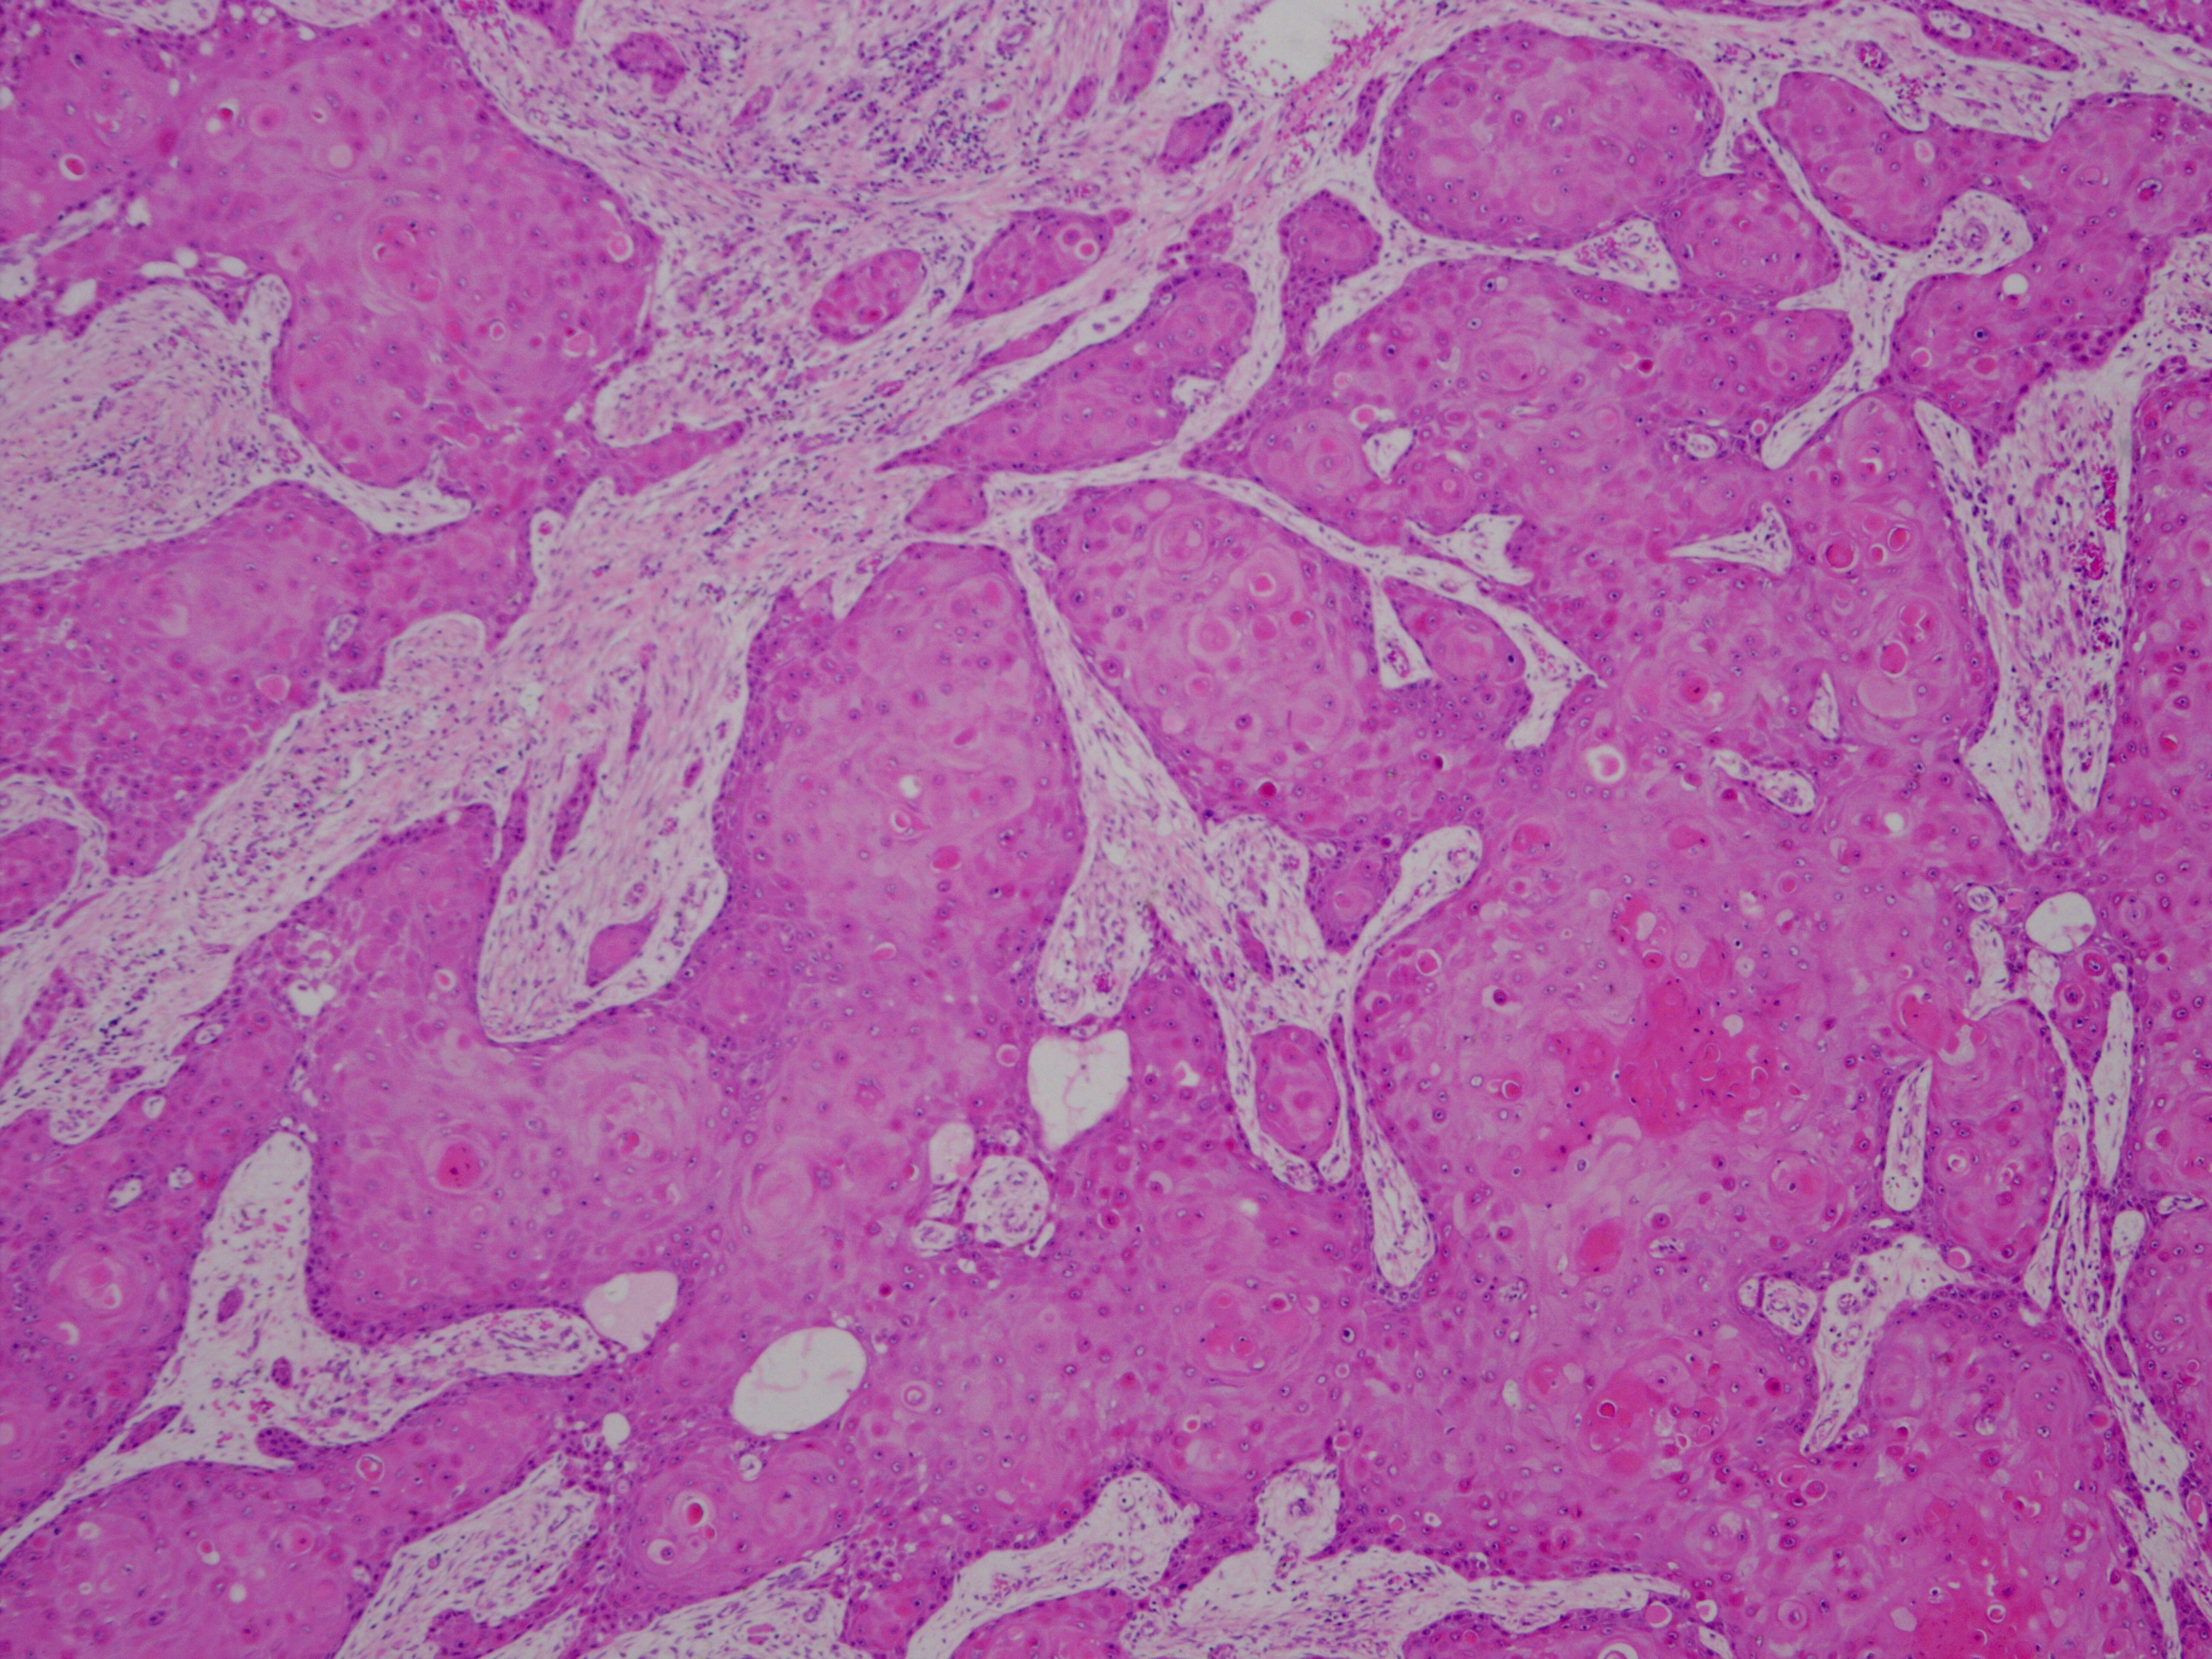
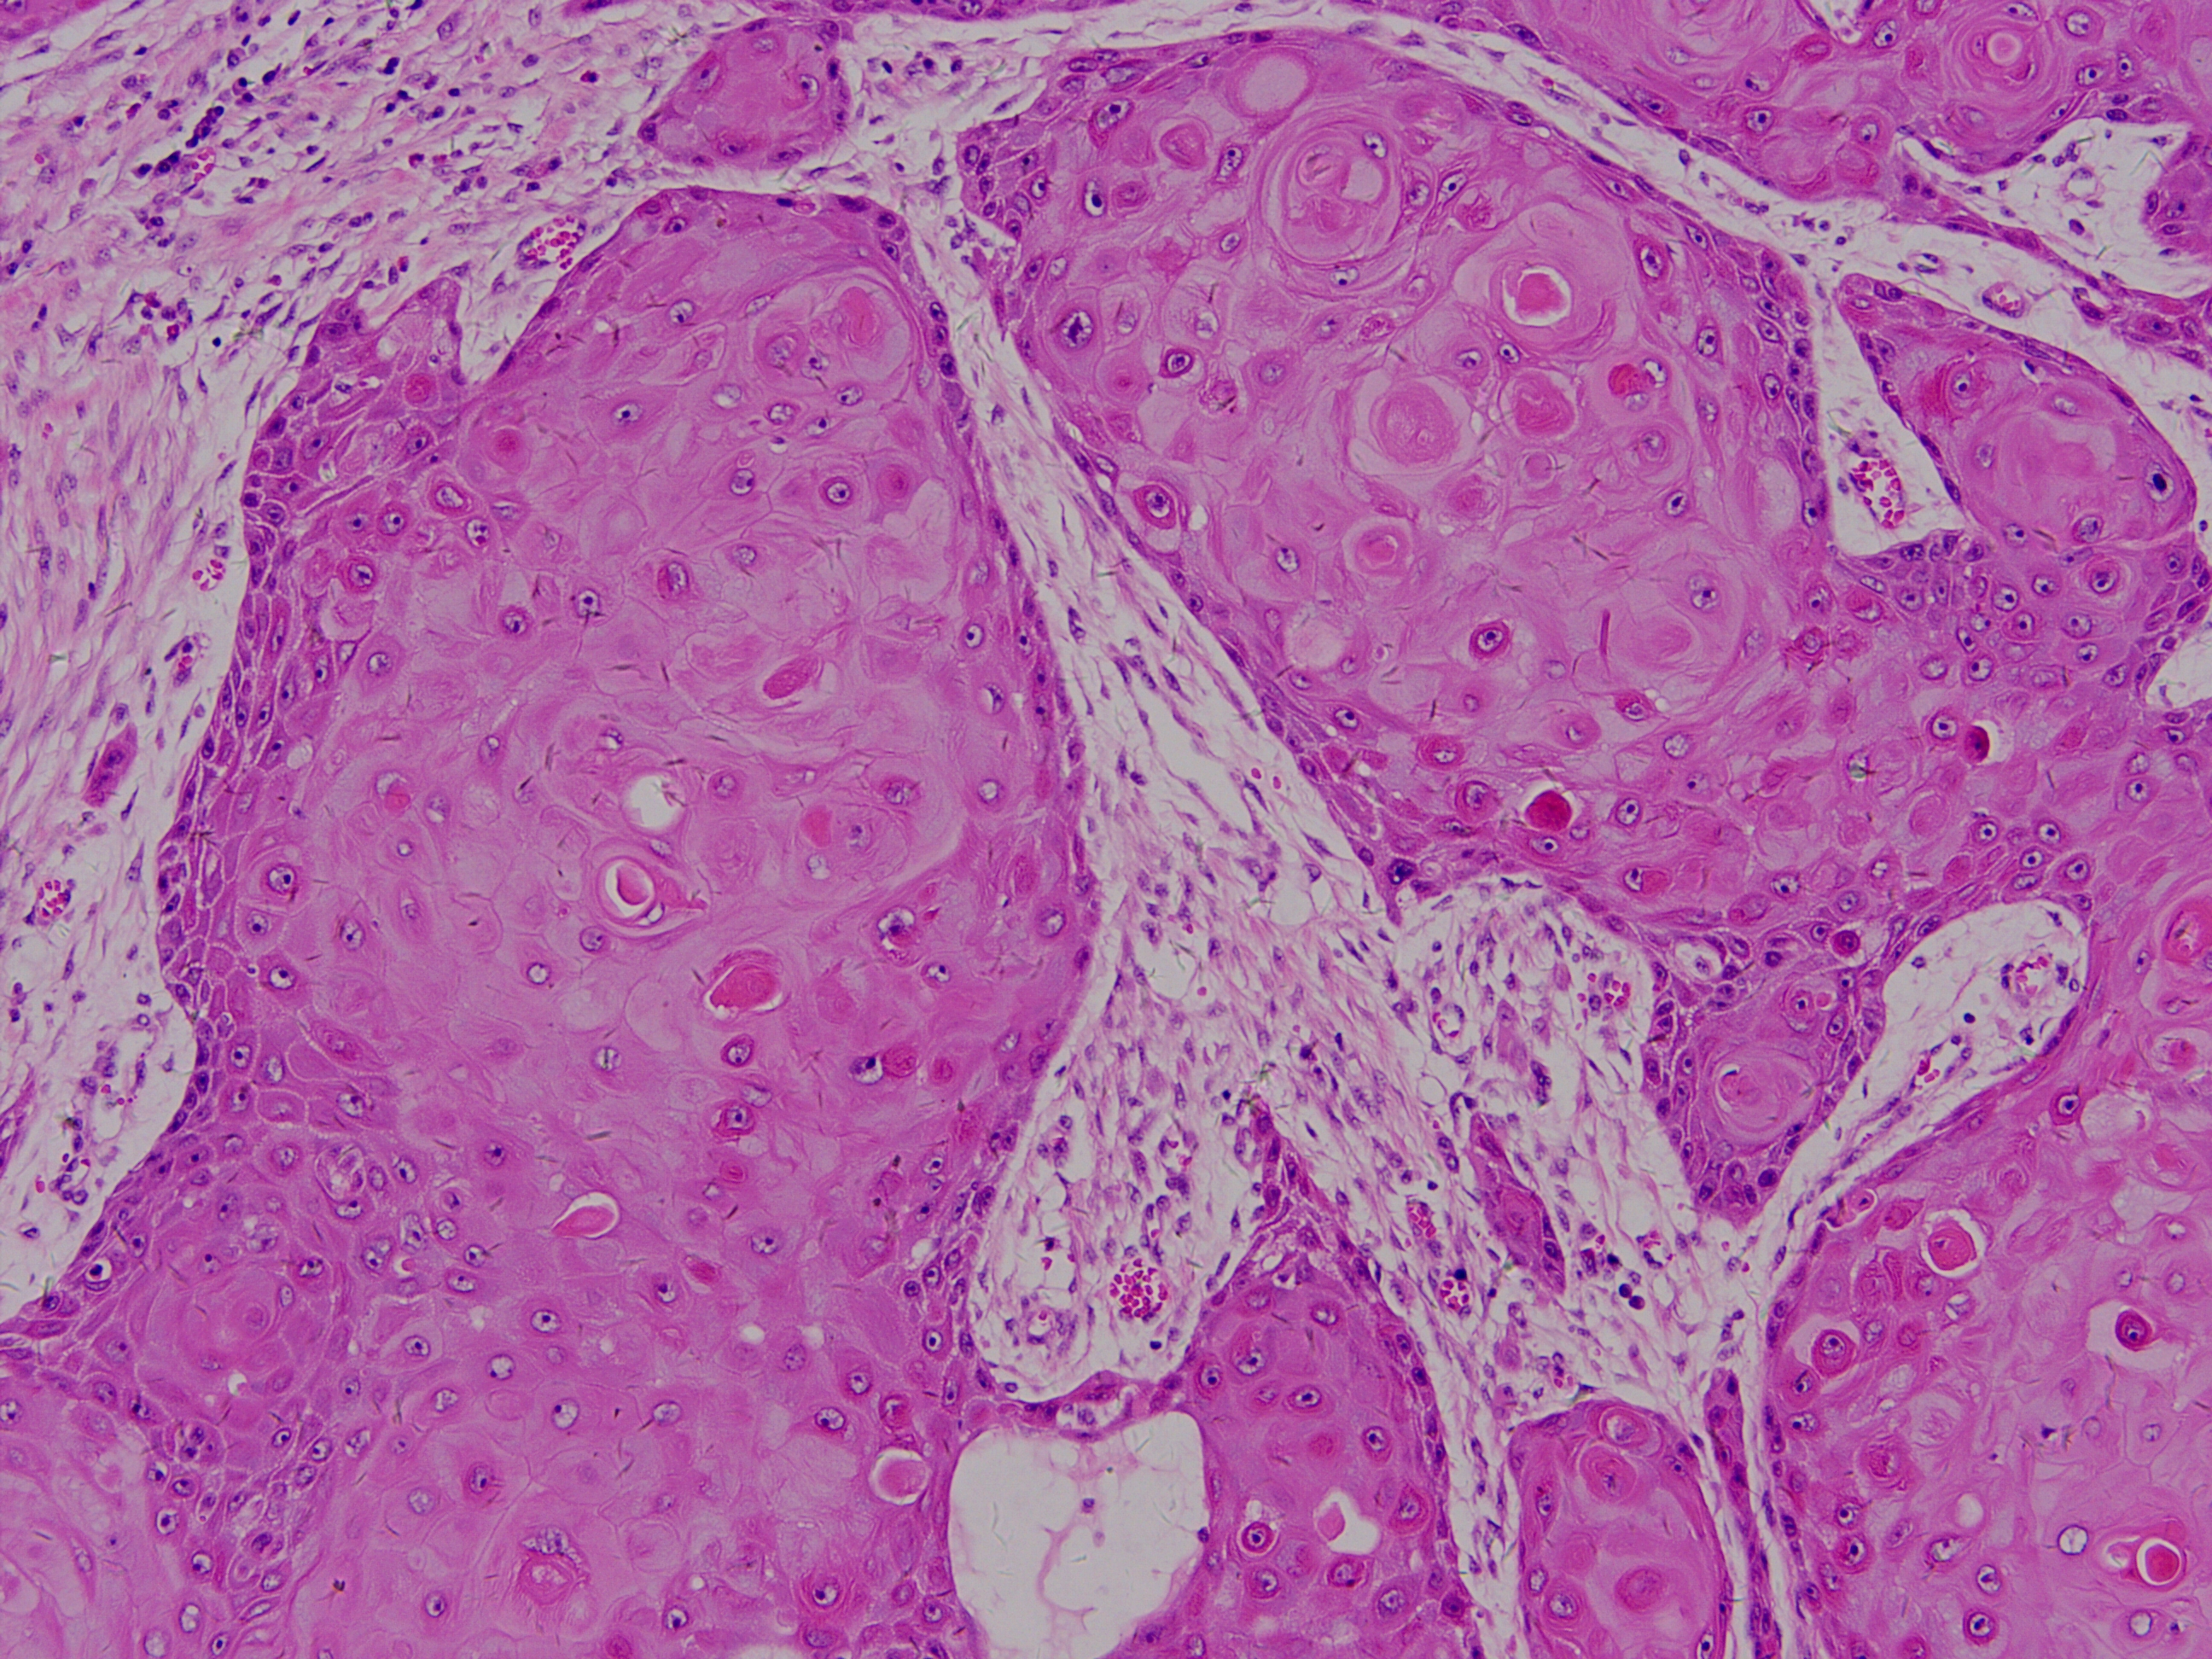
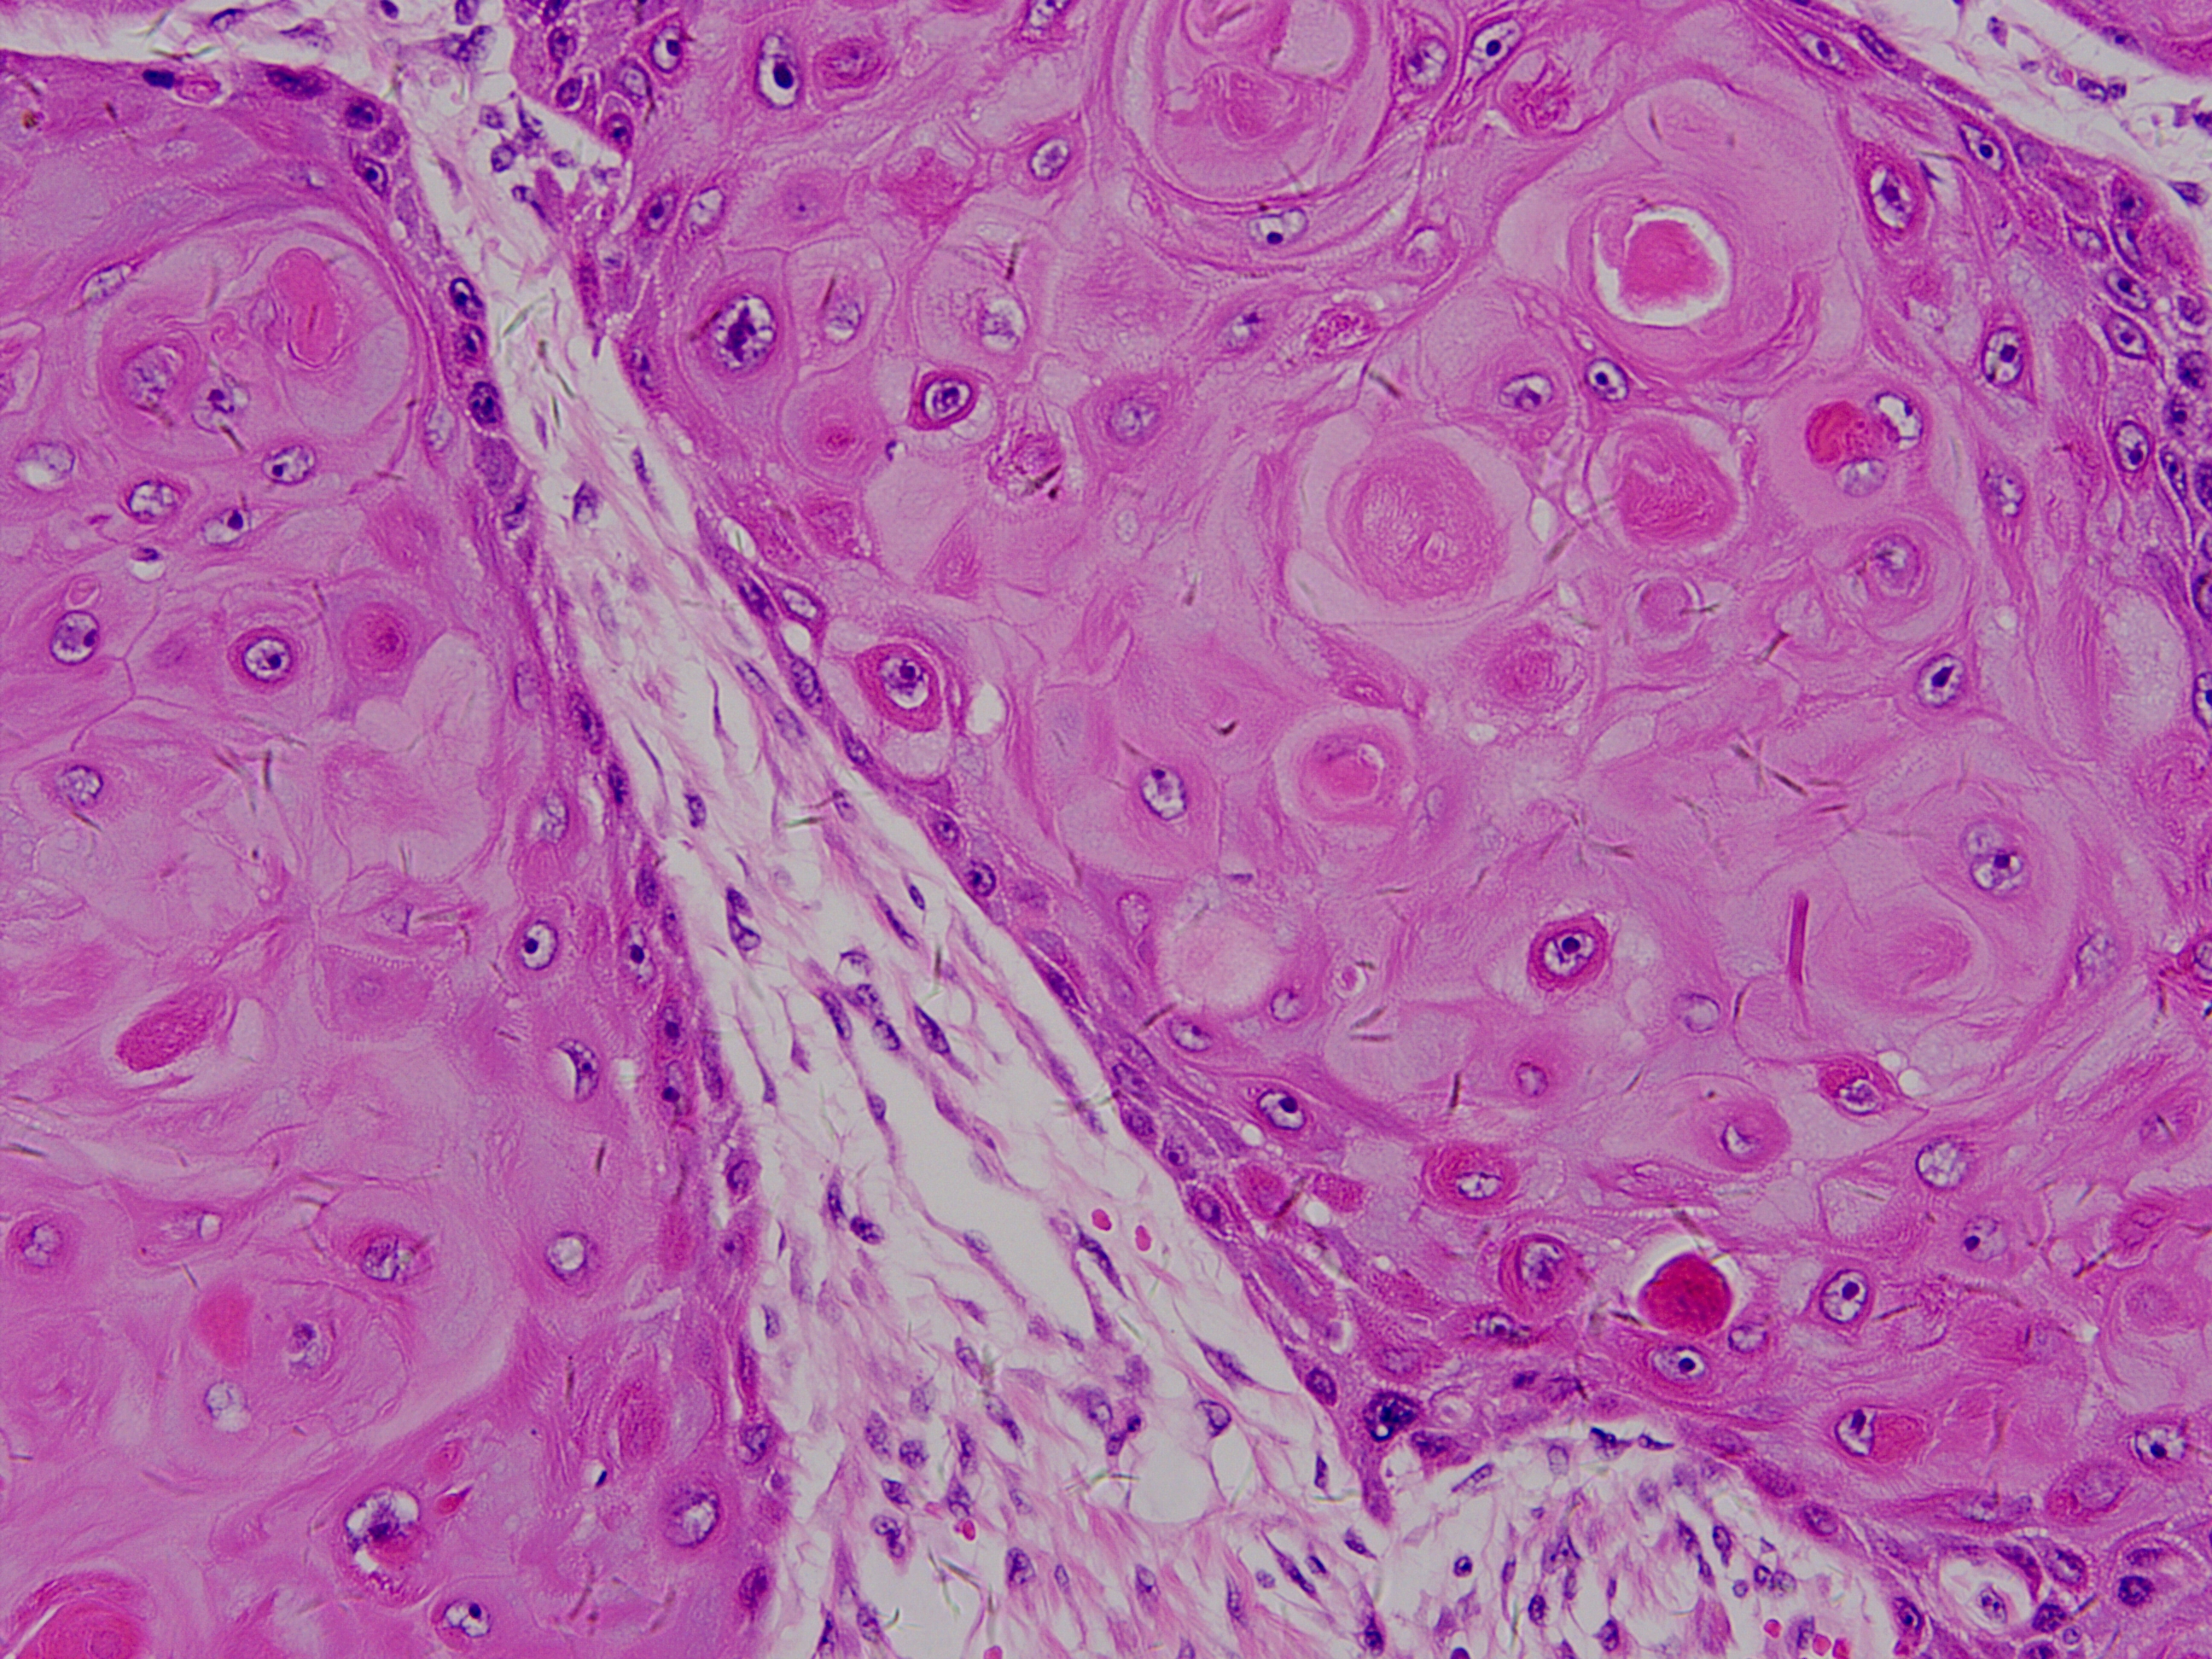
Paraffin section from the tongue, H&E: three microscope photos from the center of the lesion with objectives of 4×, 10× and 20×, in that order.
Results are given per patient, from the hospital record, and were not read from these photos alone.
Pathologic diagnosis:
Squamous cell carcinoma (SCC), well differentiated.
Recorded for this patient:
The record does not list perineural invasion (PNI), vascular invasion or lymph node metastasis. The resection margin was negative.